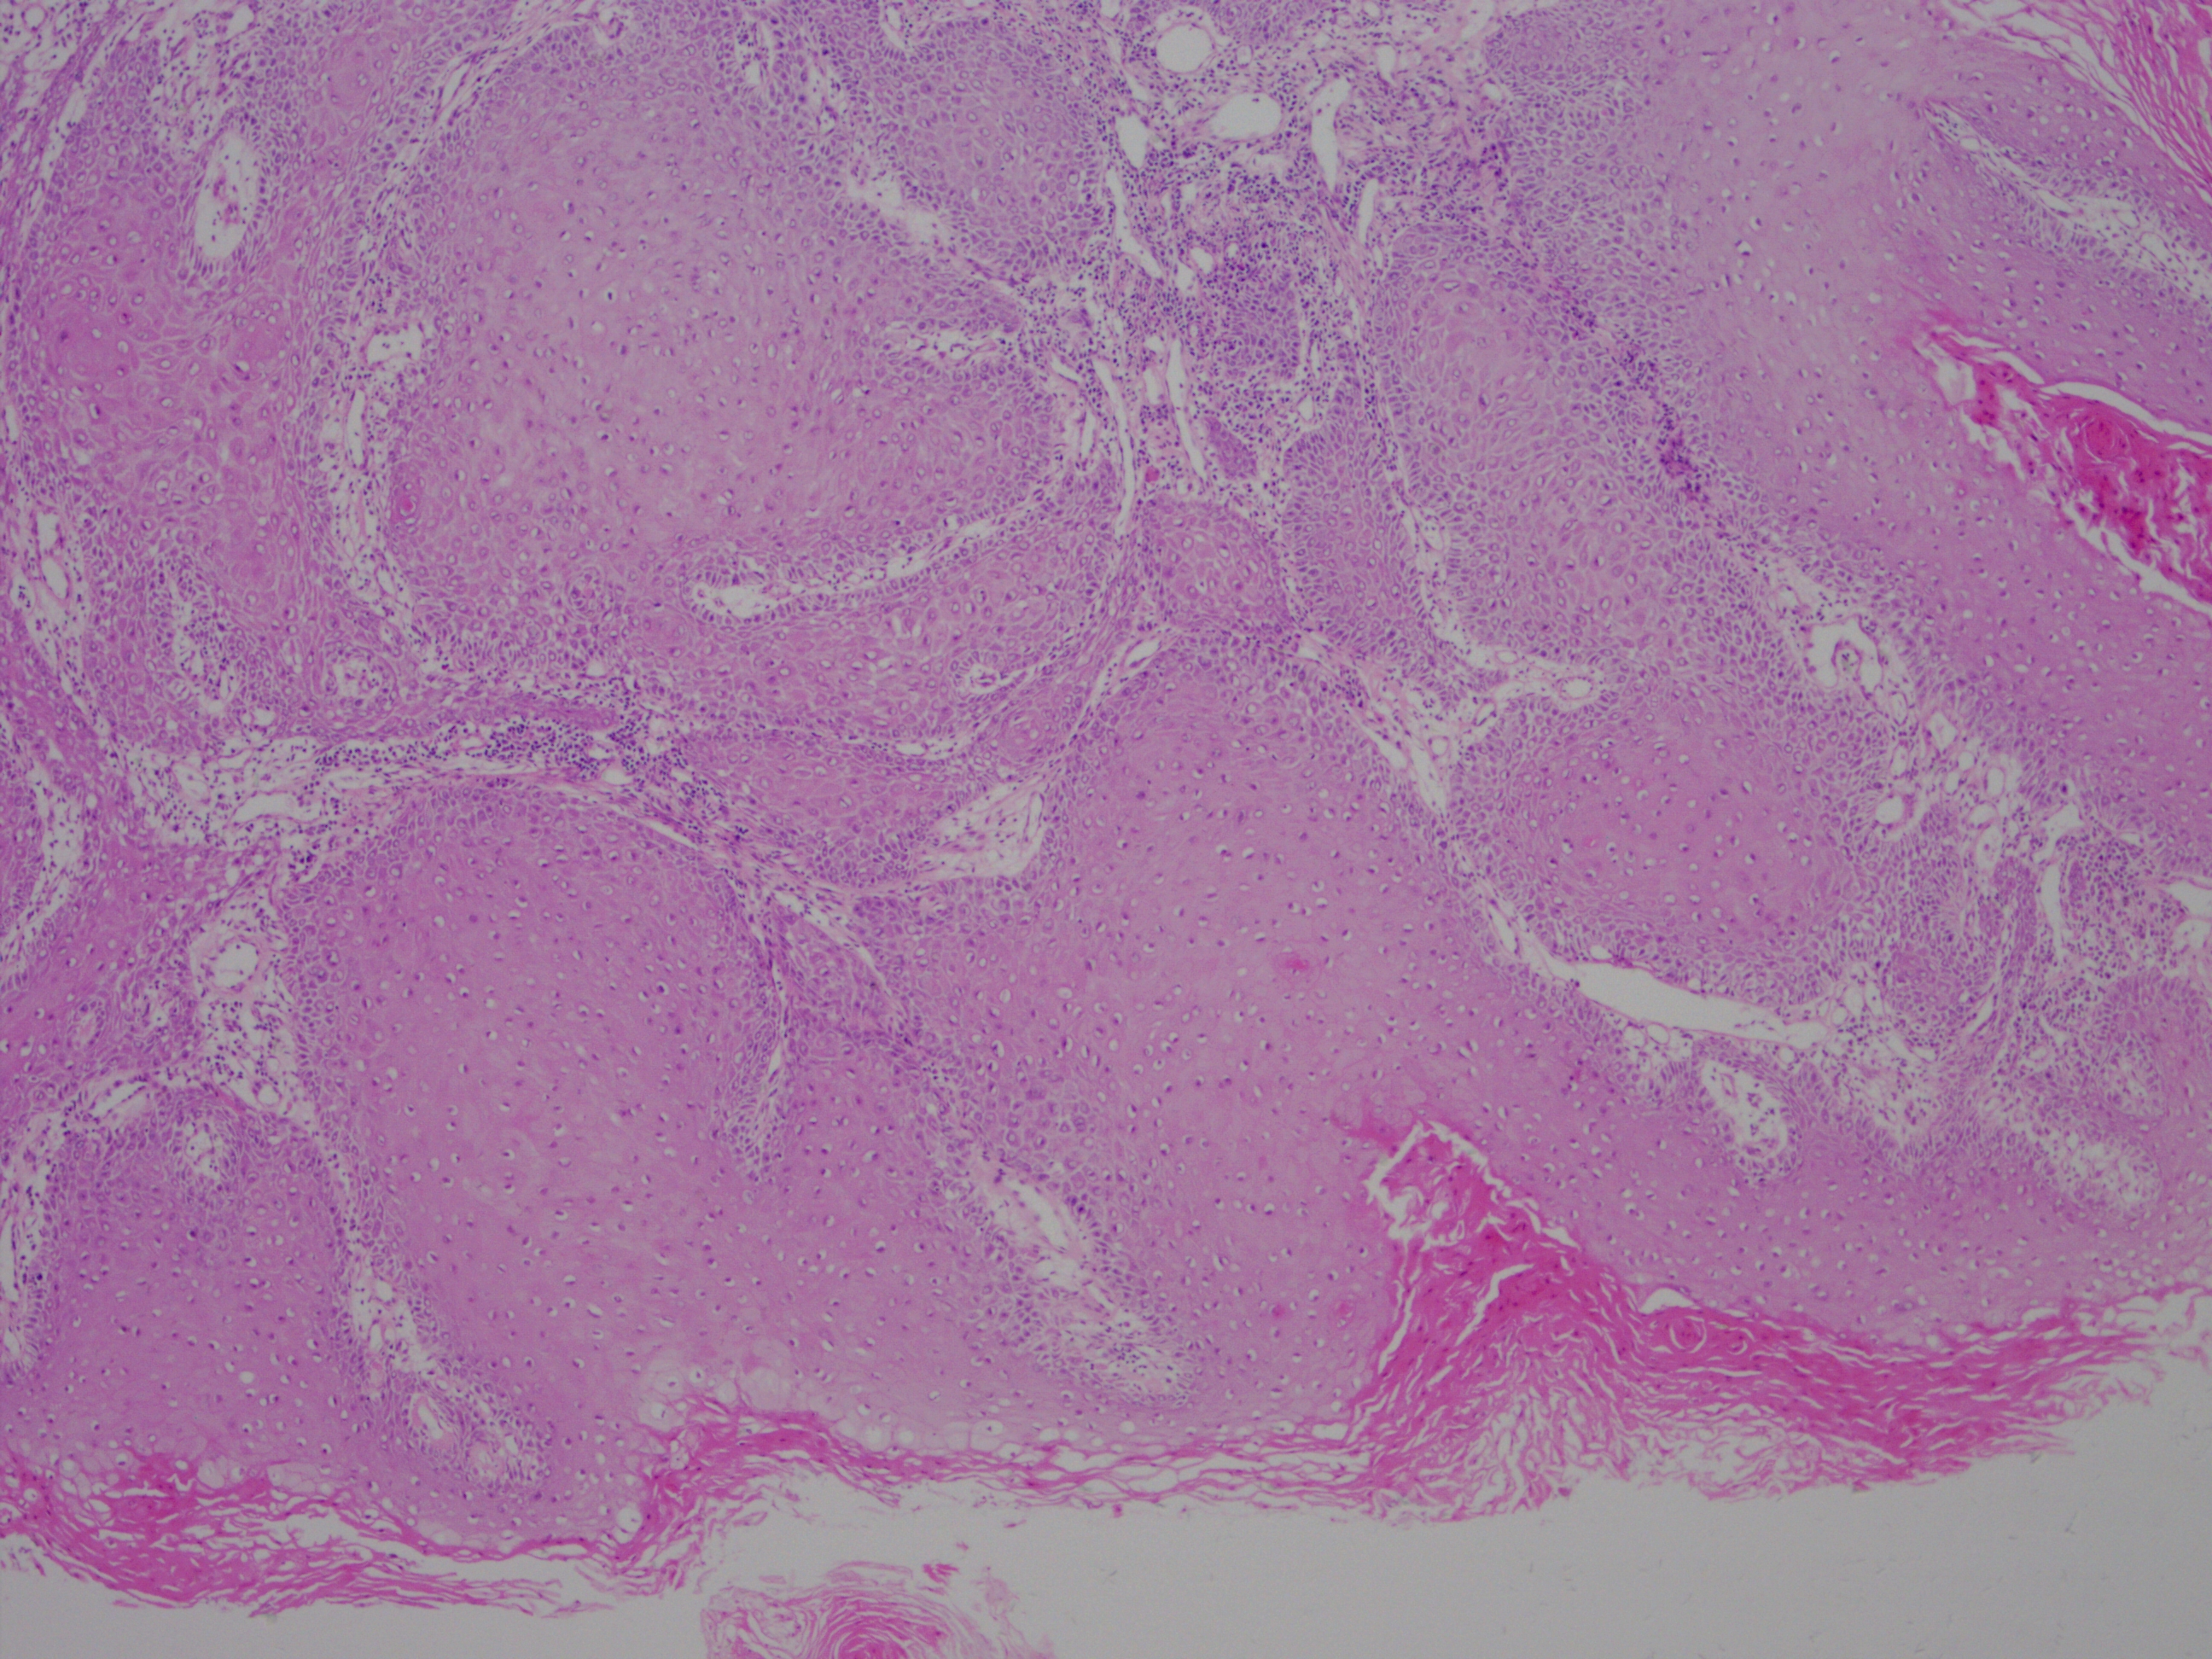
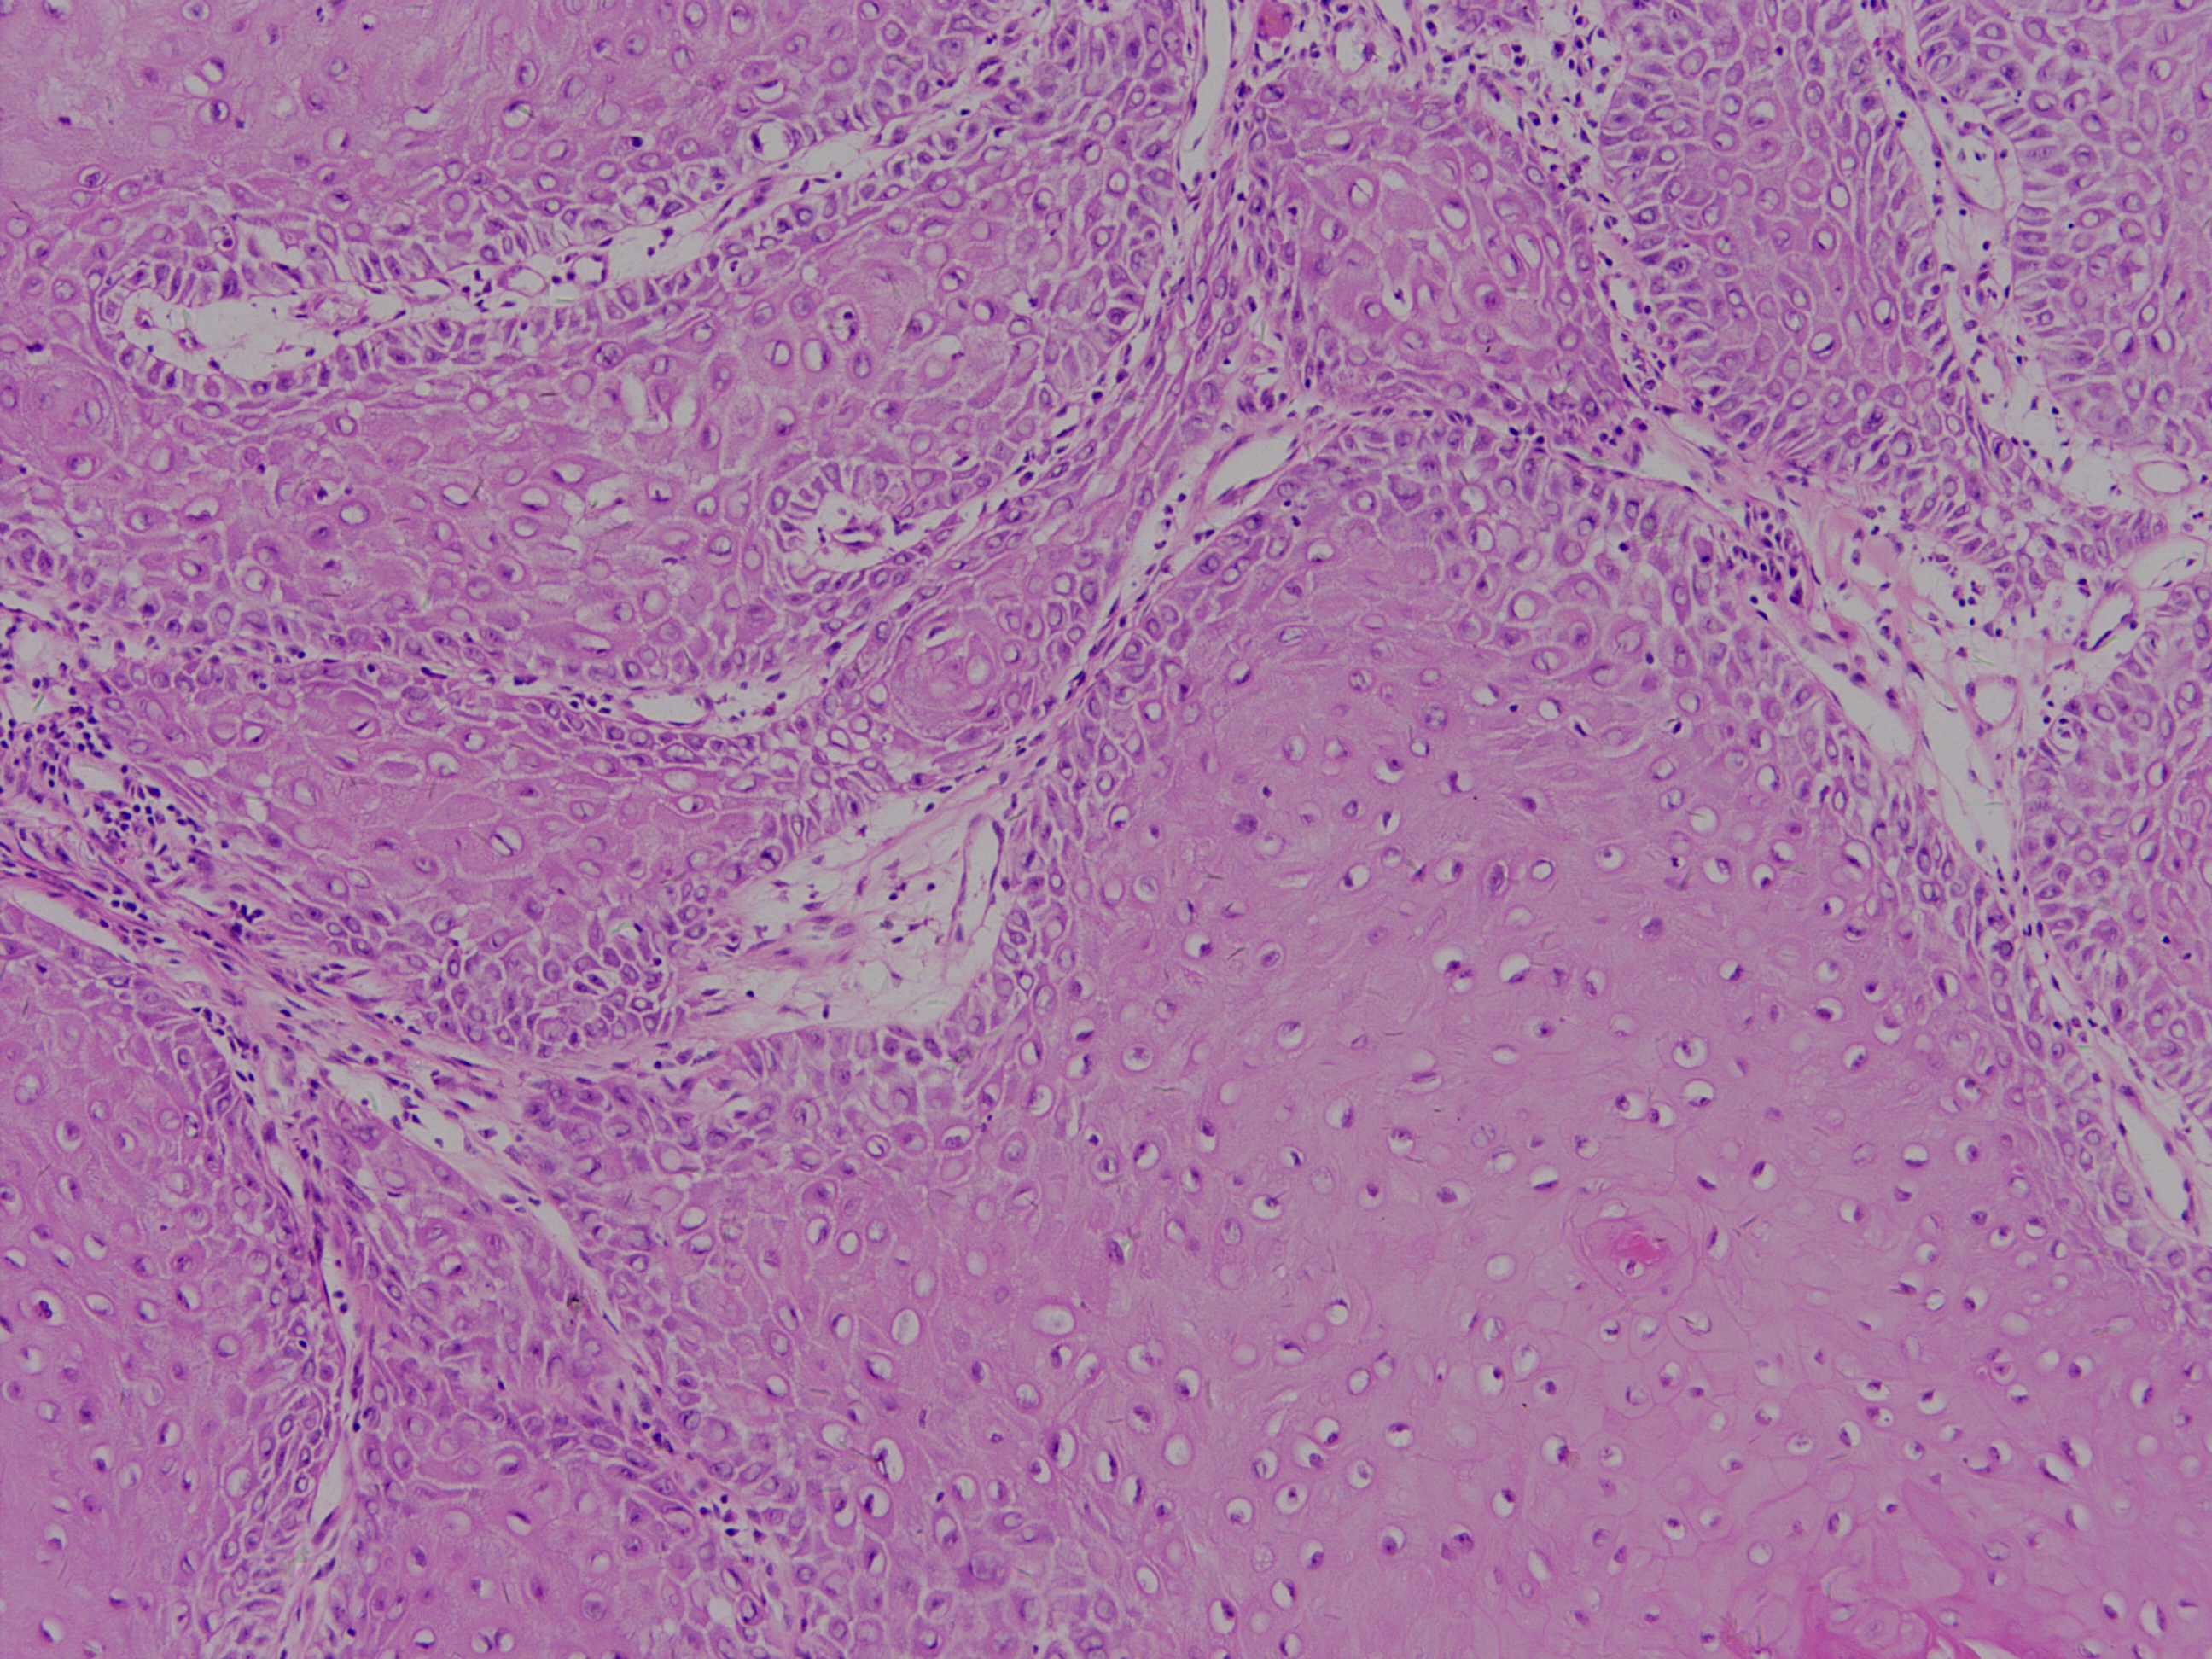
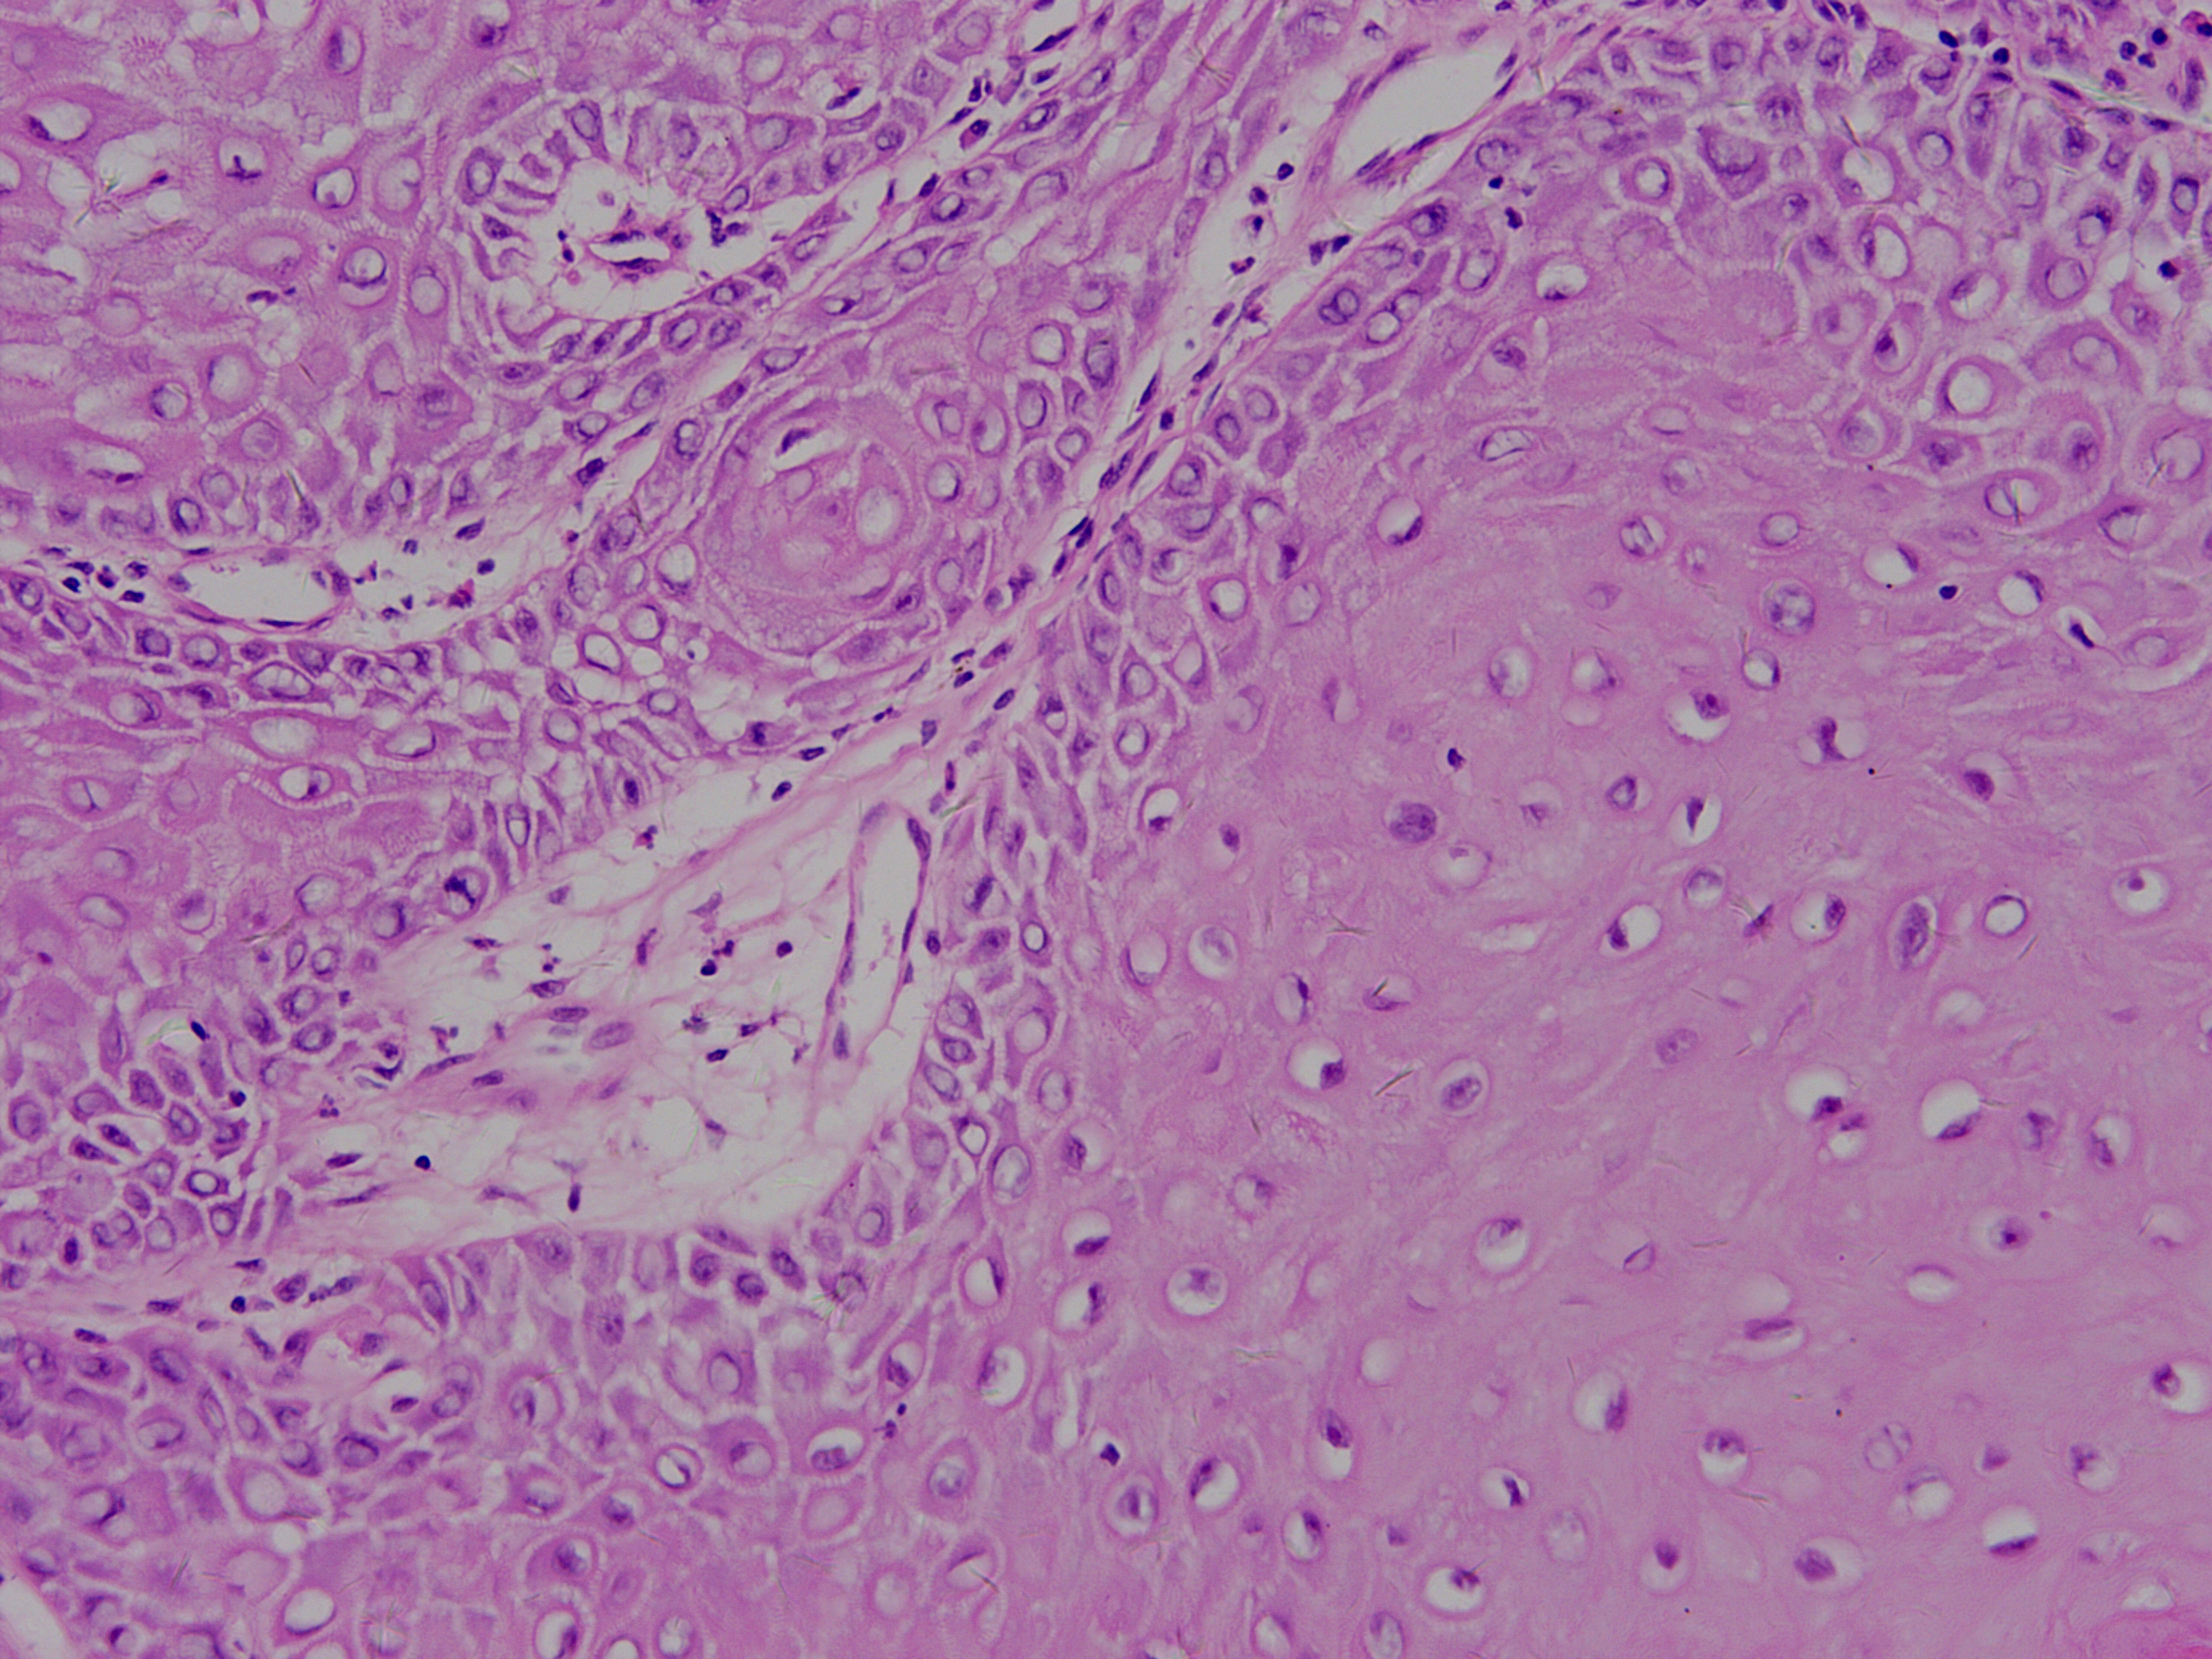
Three views of one area at ×40, ×100 and ×200, in that order: a lesion removed from the tongue, stained with H&E, showing the tumor core.
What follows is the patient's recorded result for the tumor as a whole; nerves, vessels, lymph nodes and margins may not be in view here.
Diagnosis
Oral squamous cell carcinoma, well differentiated.
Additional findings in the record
The record shows no vascular invasion or perineural invasion. The record gives the resection margin as clear of tumor.